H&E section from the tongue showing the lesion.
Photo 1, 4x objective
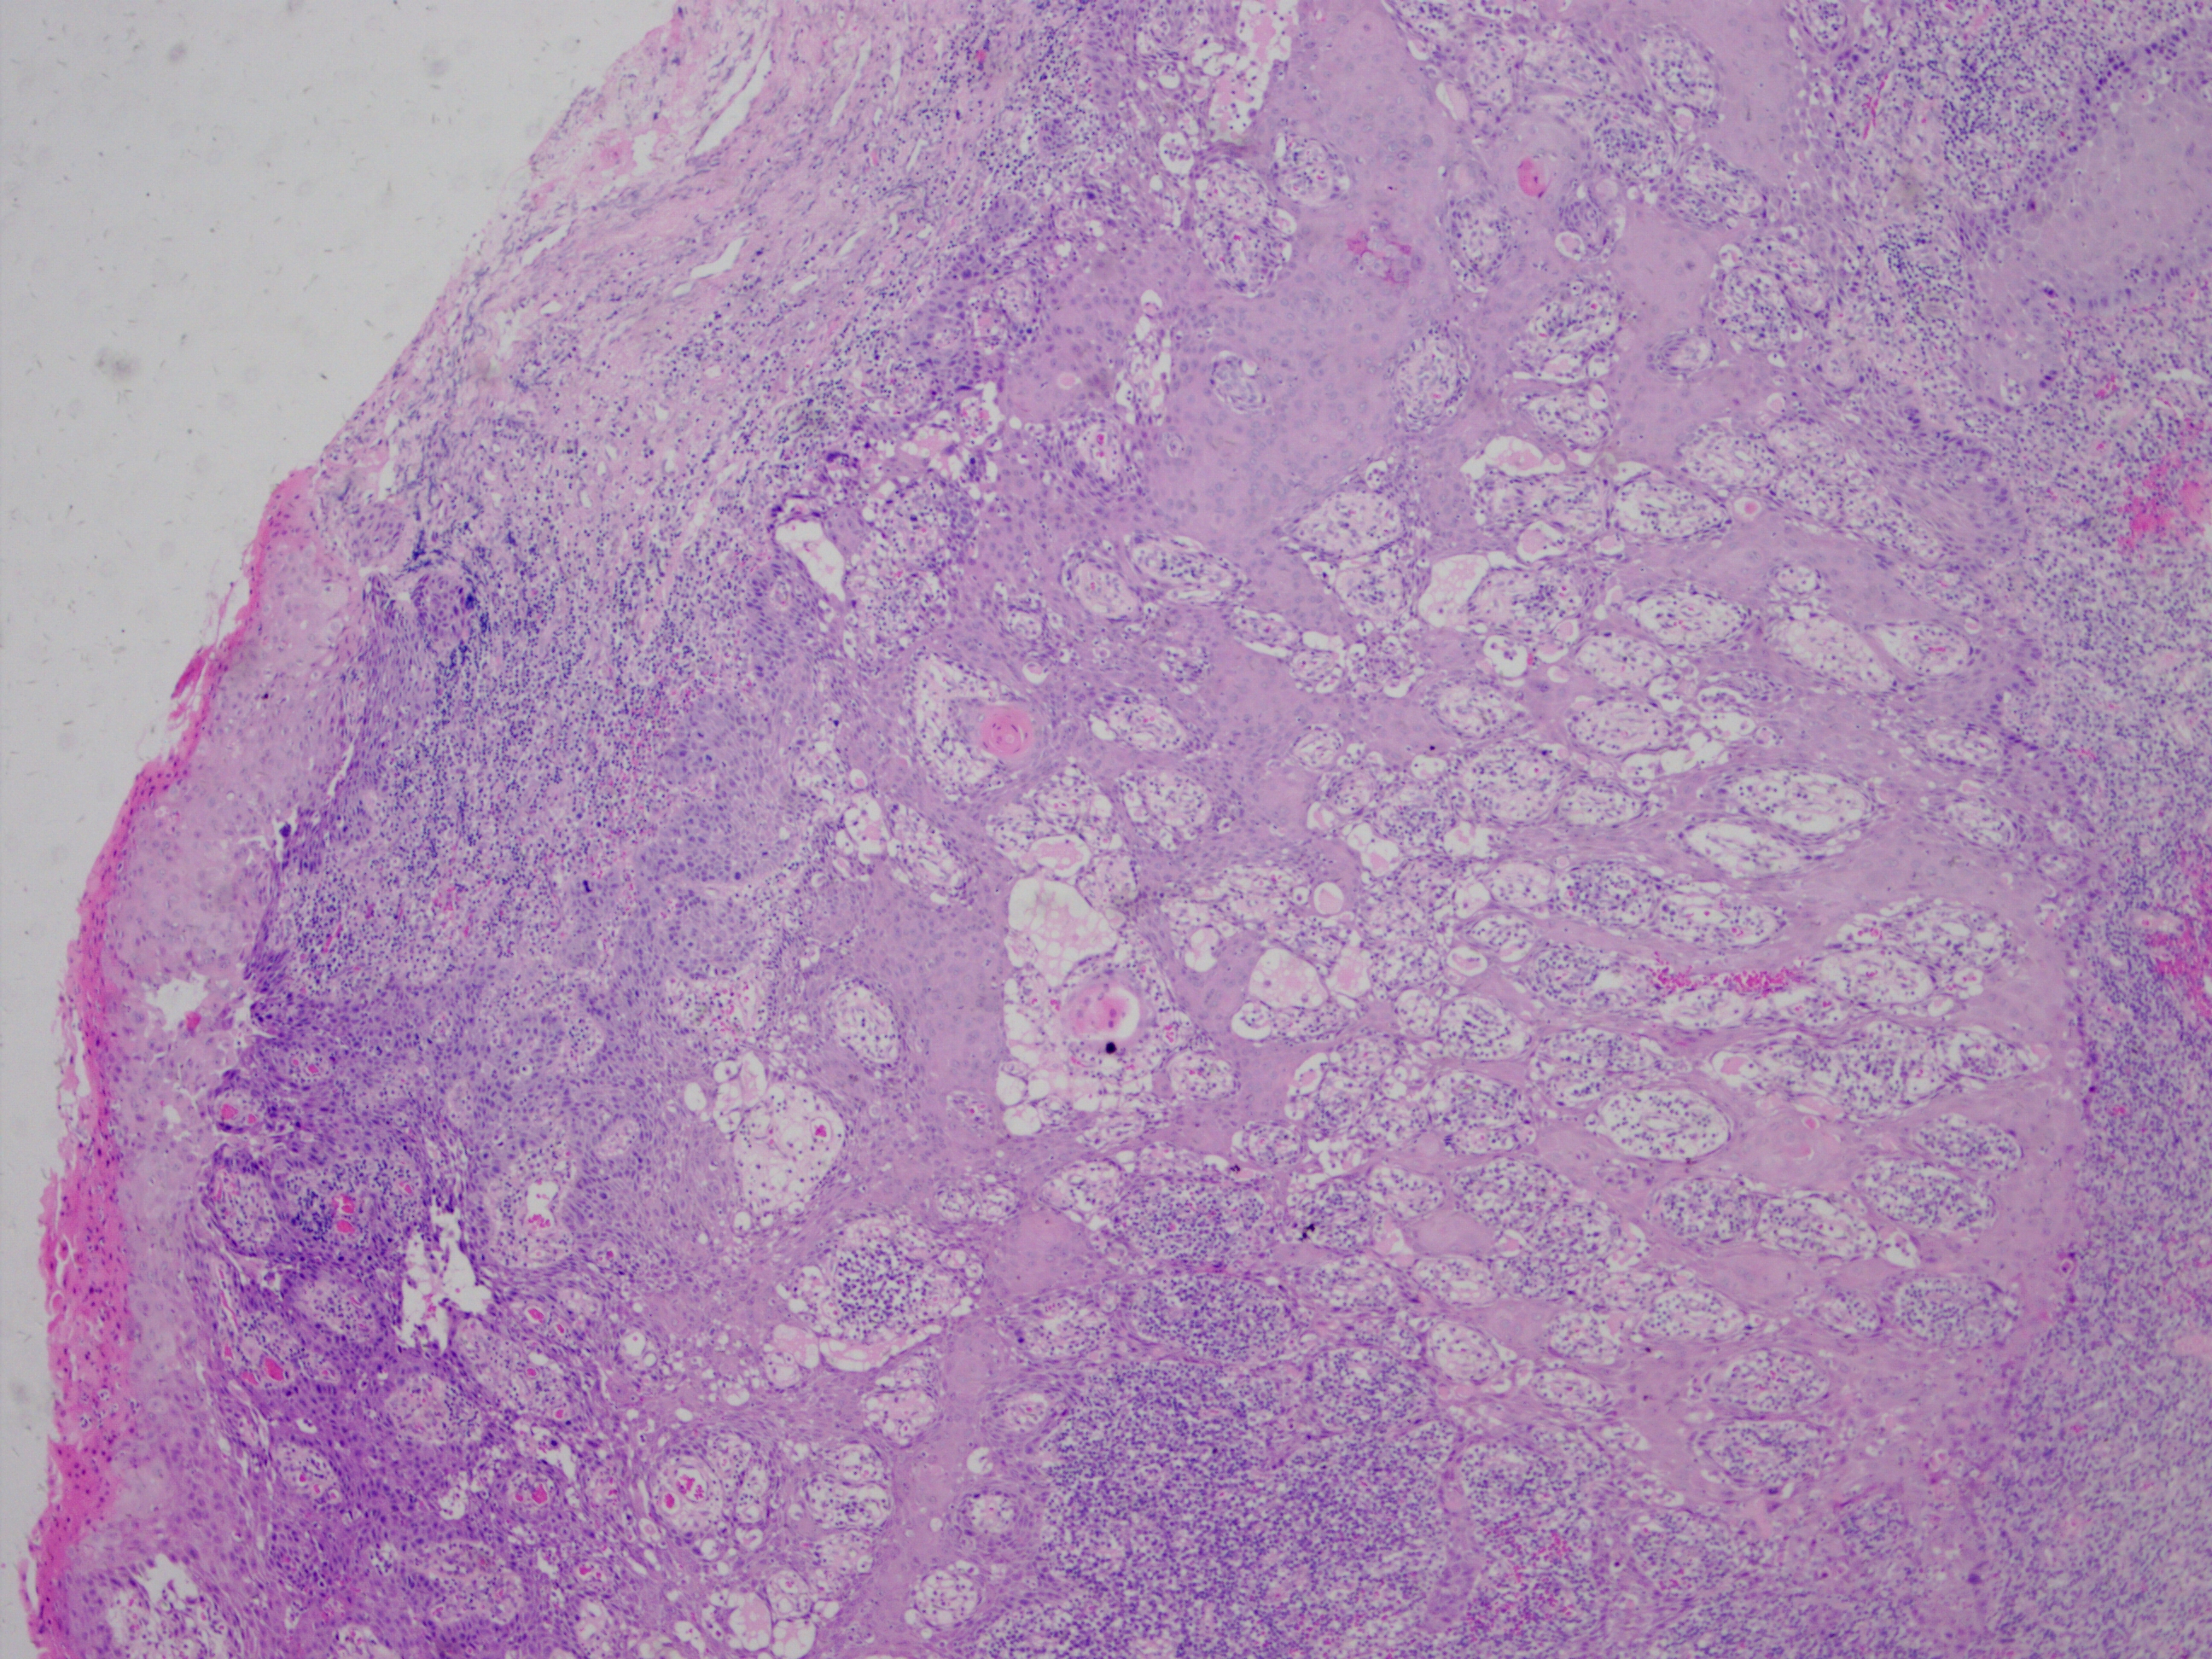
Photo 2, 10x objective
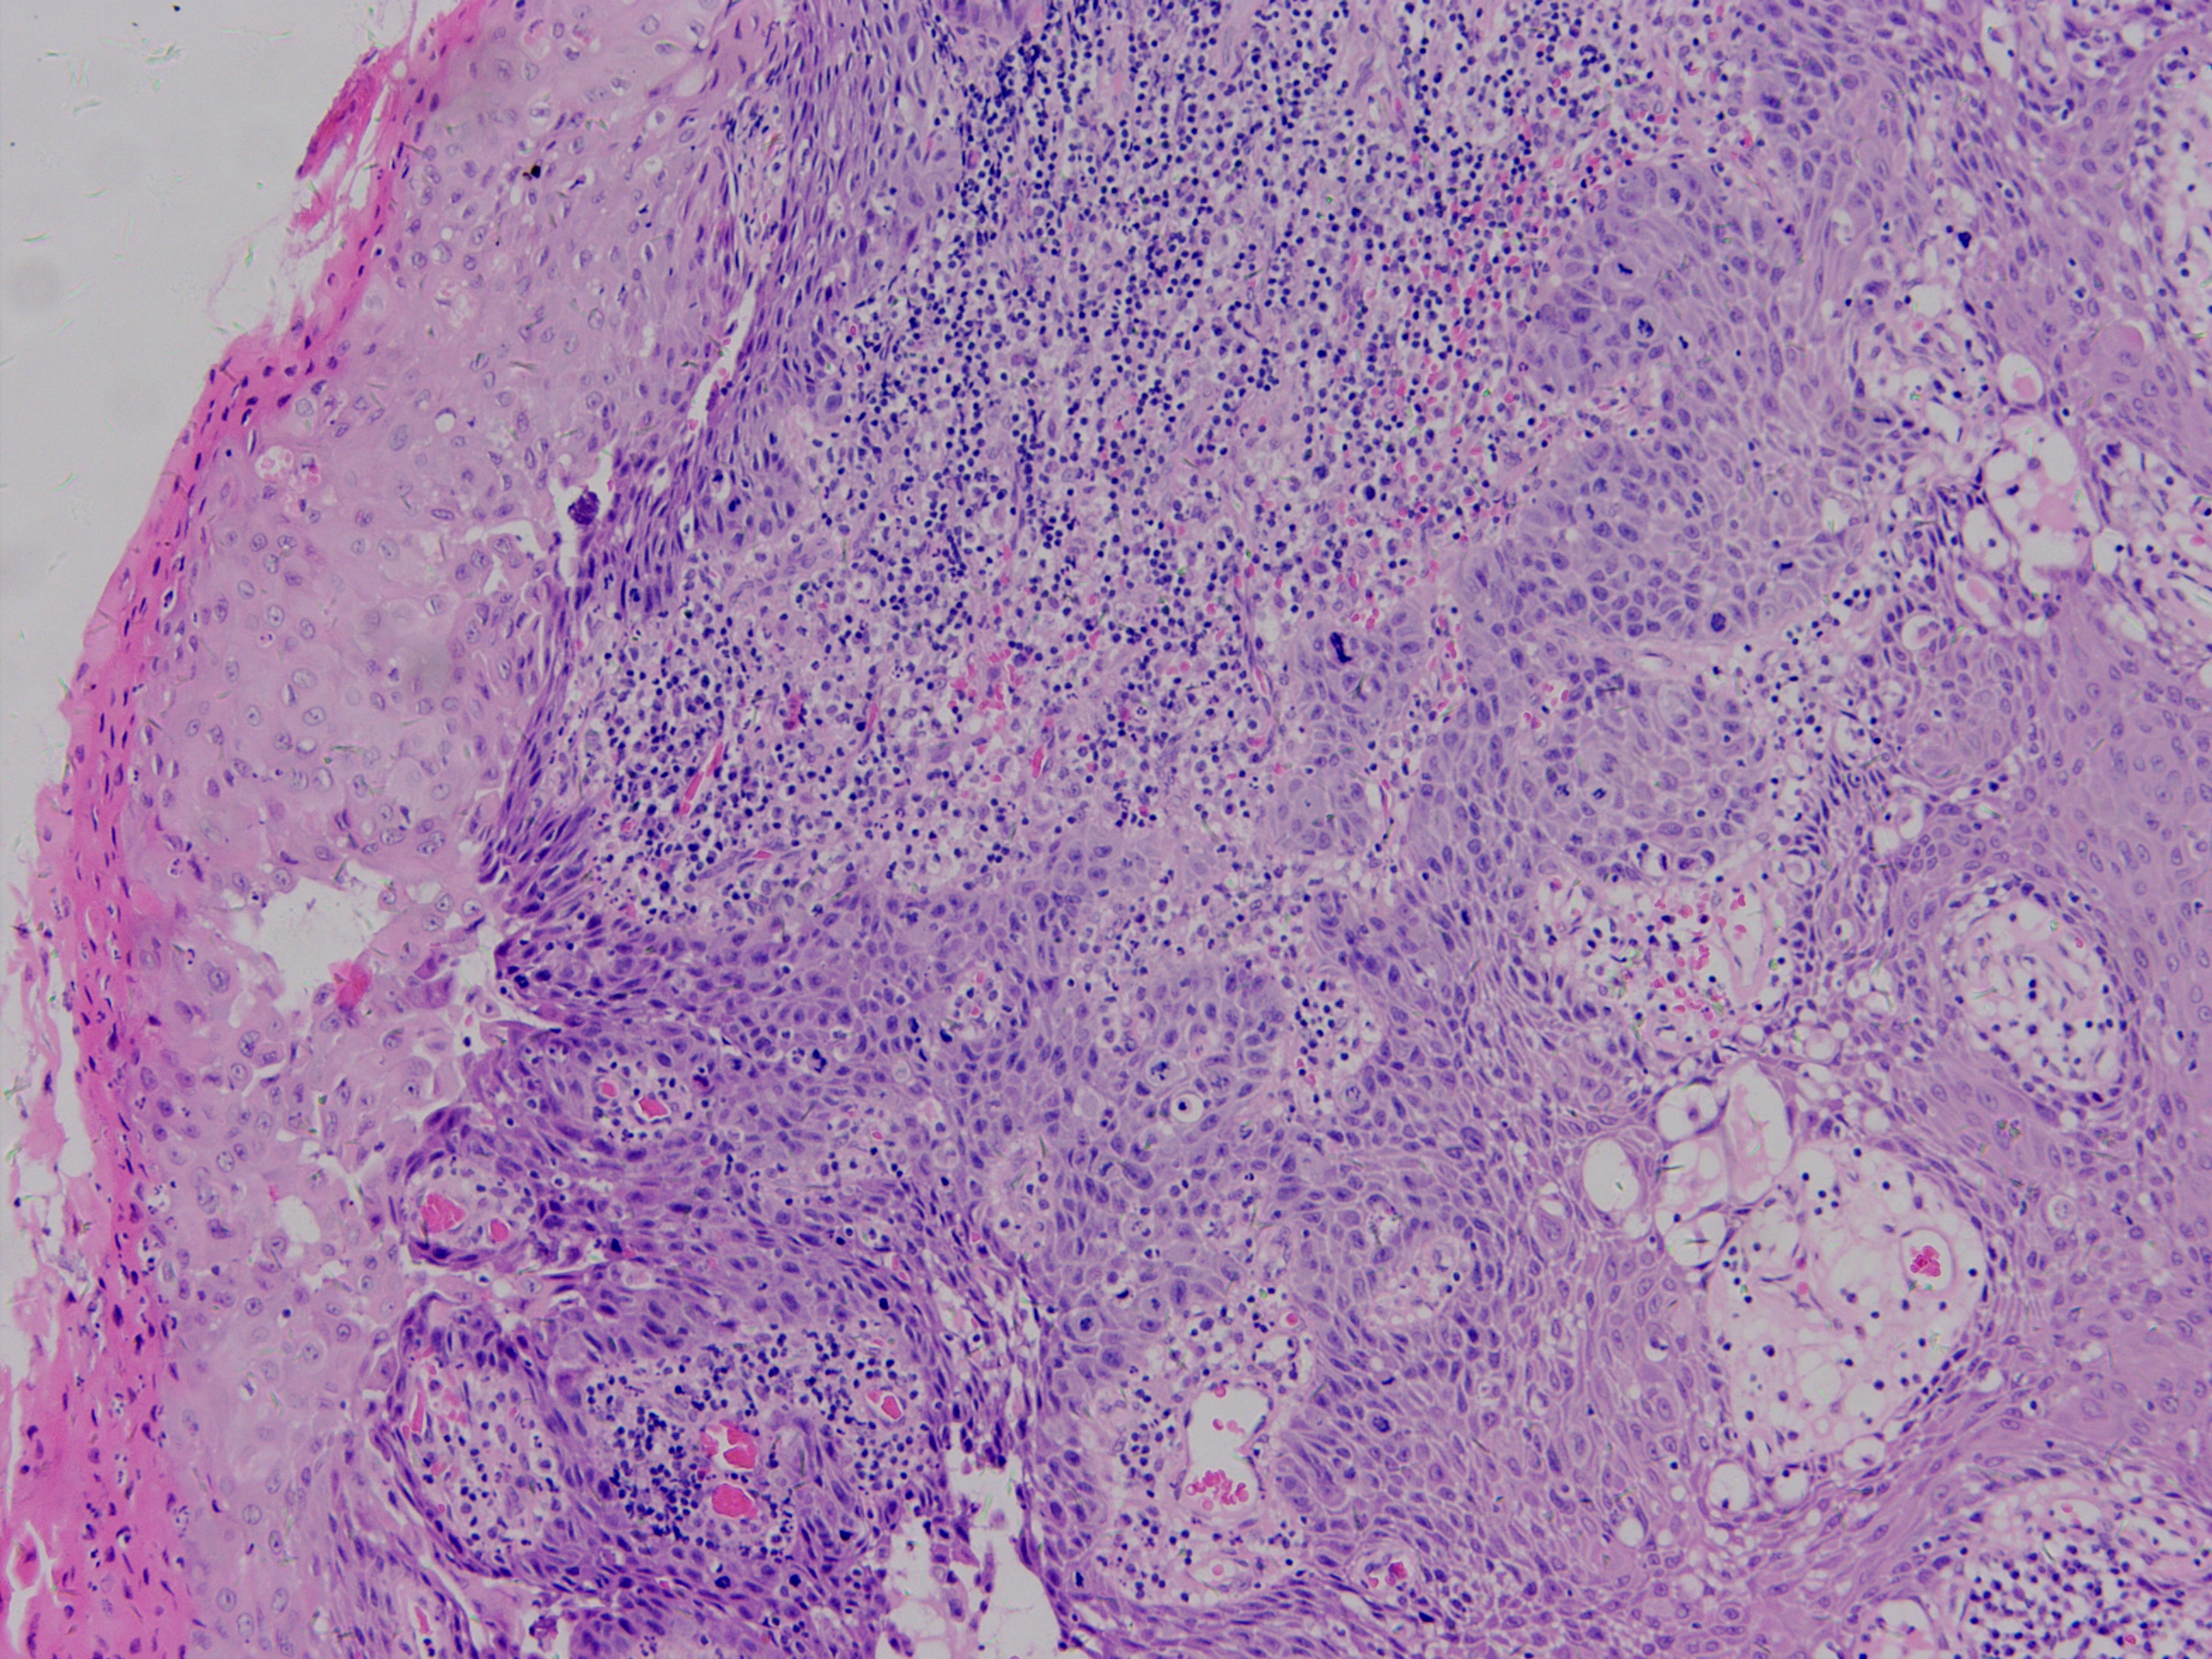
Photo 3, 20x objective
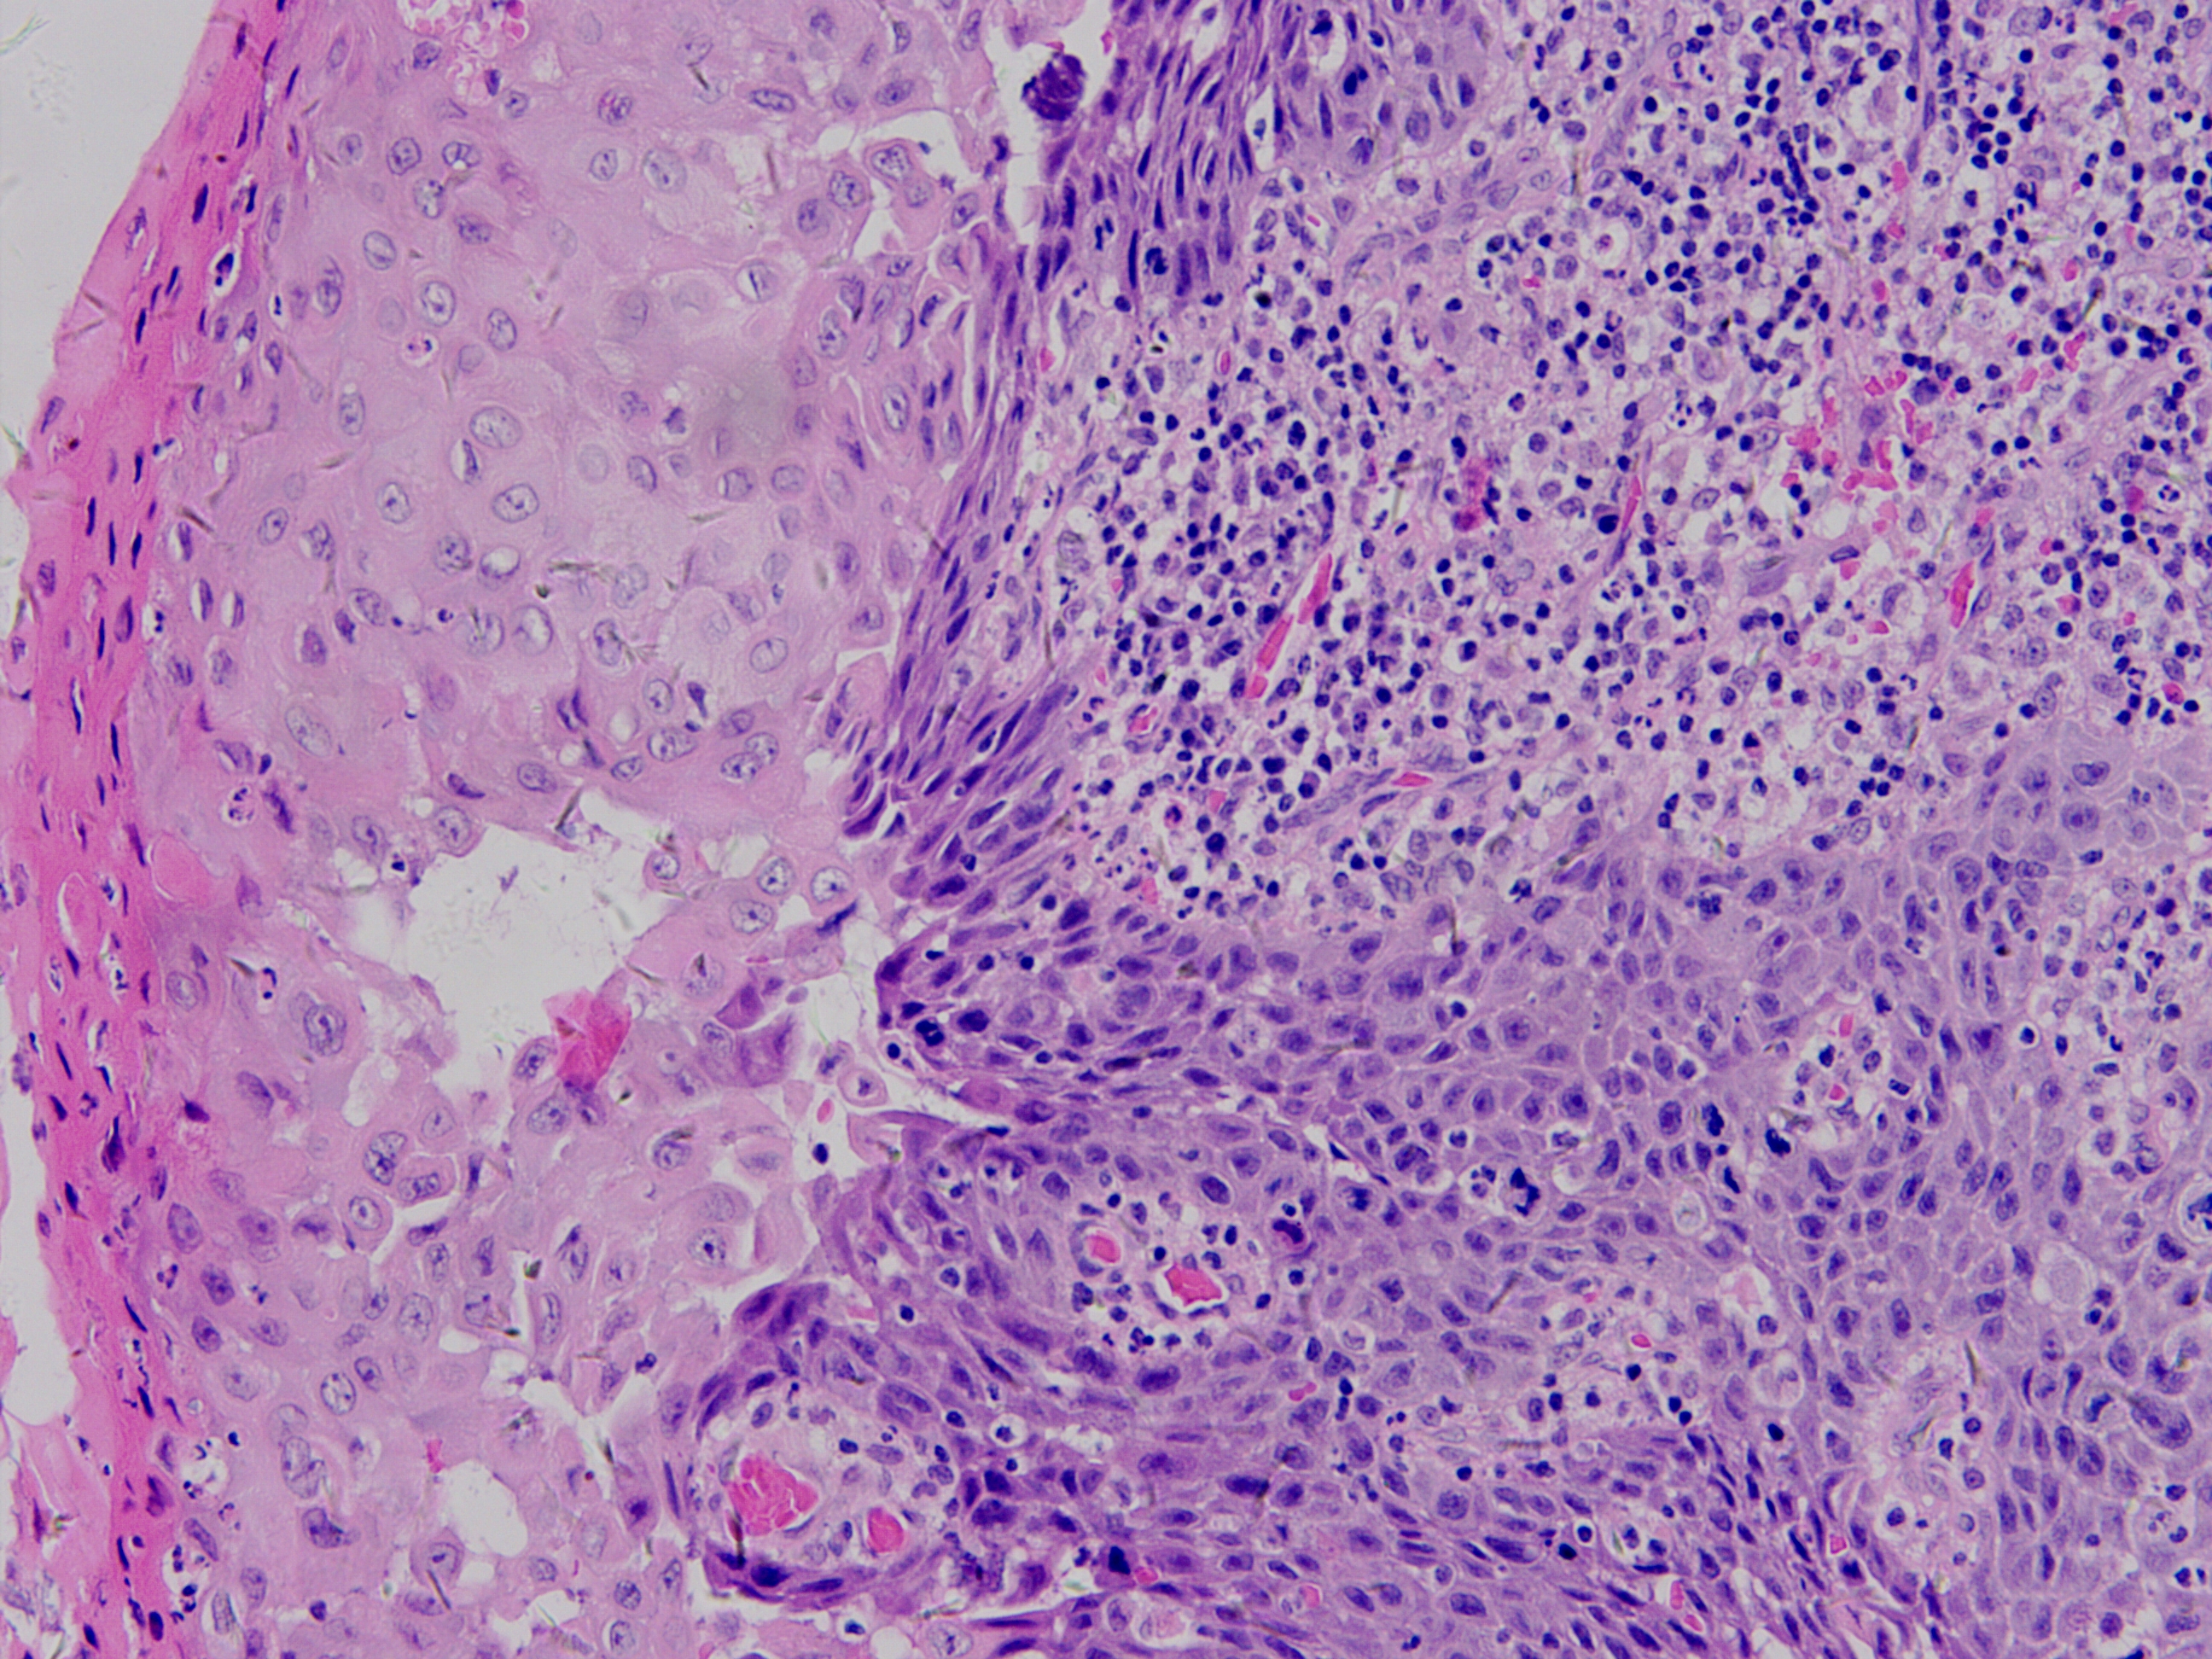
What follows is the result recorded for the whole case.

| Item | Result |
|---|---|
| Diagnosis | oral squamous cell carcinoma |
| Differentiation | moderately differentiated |